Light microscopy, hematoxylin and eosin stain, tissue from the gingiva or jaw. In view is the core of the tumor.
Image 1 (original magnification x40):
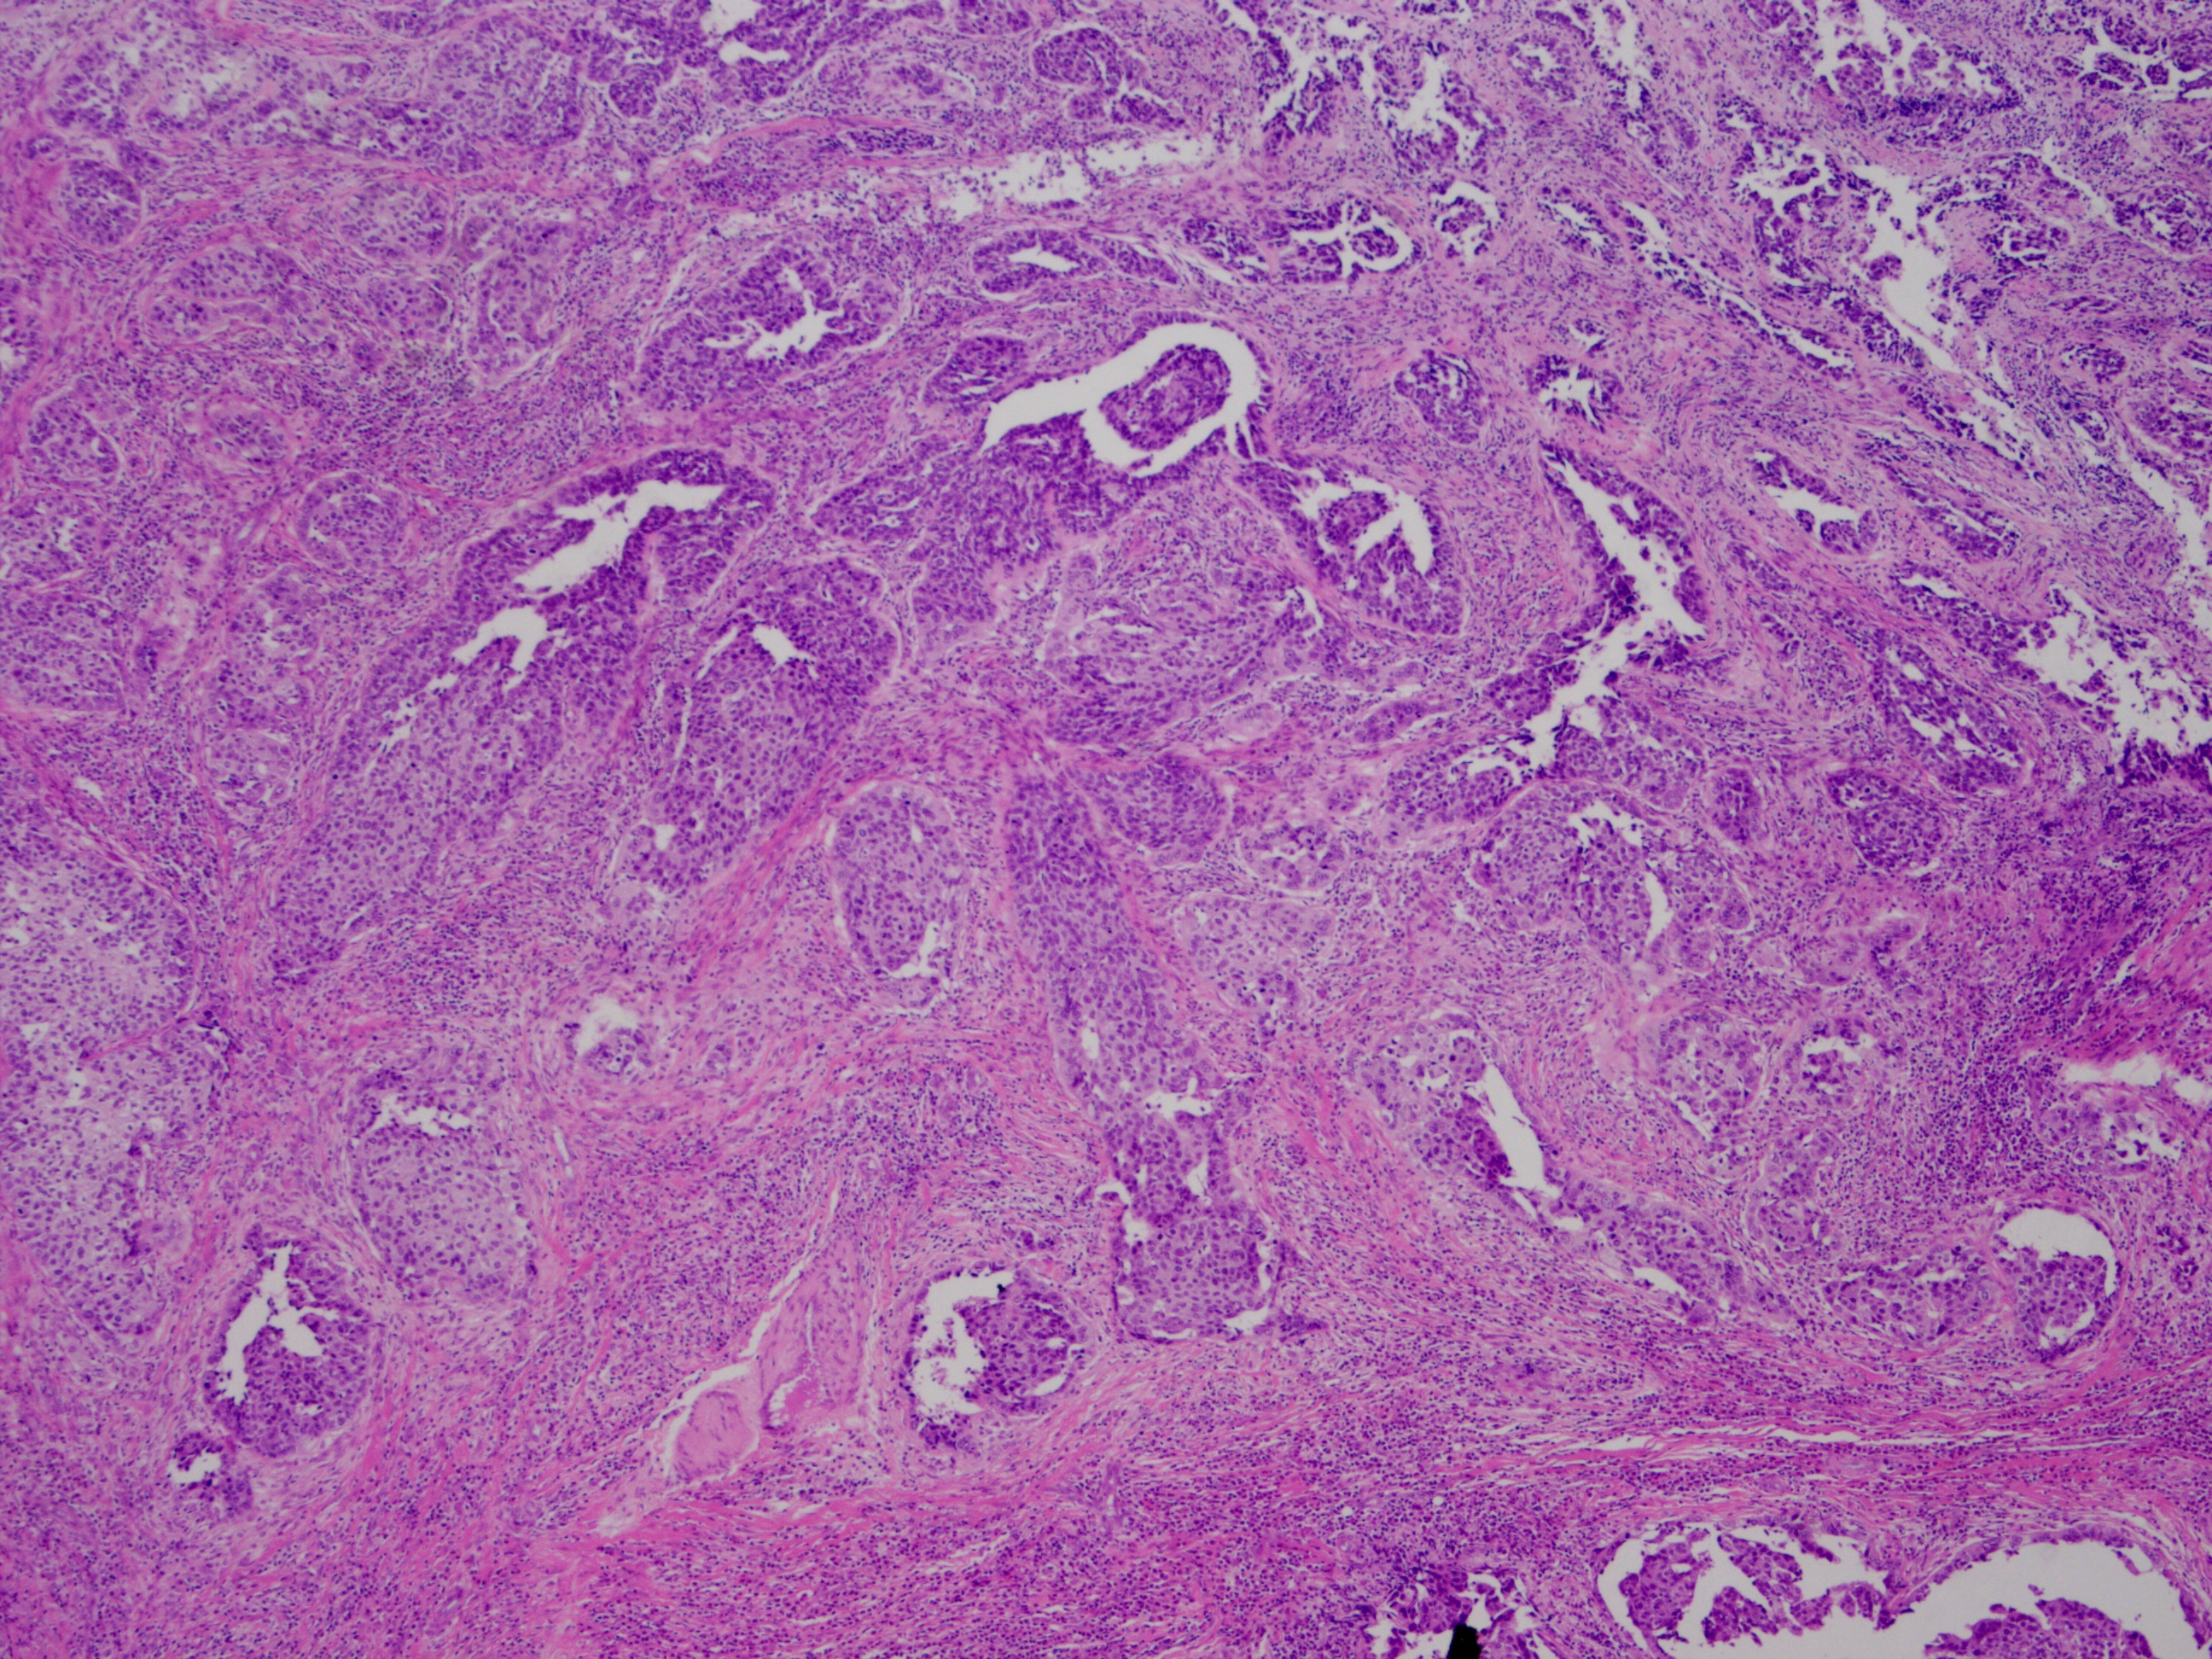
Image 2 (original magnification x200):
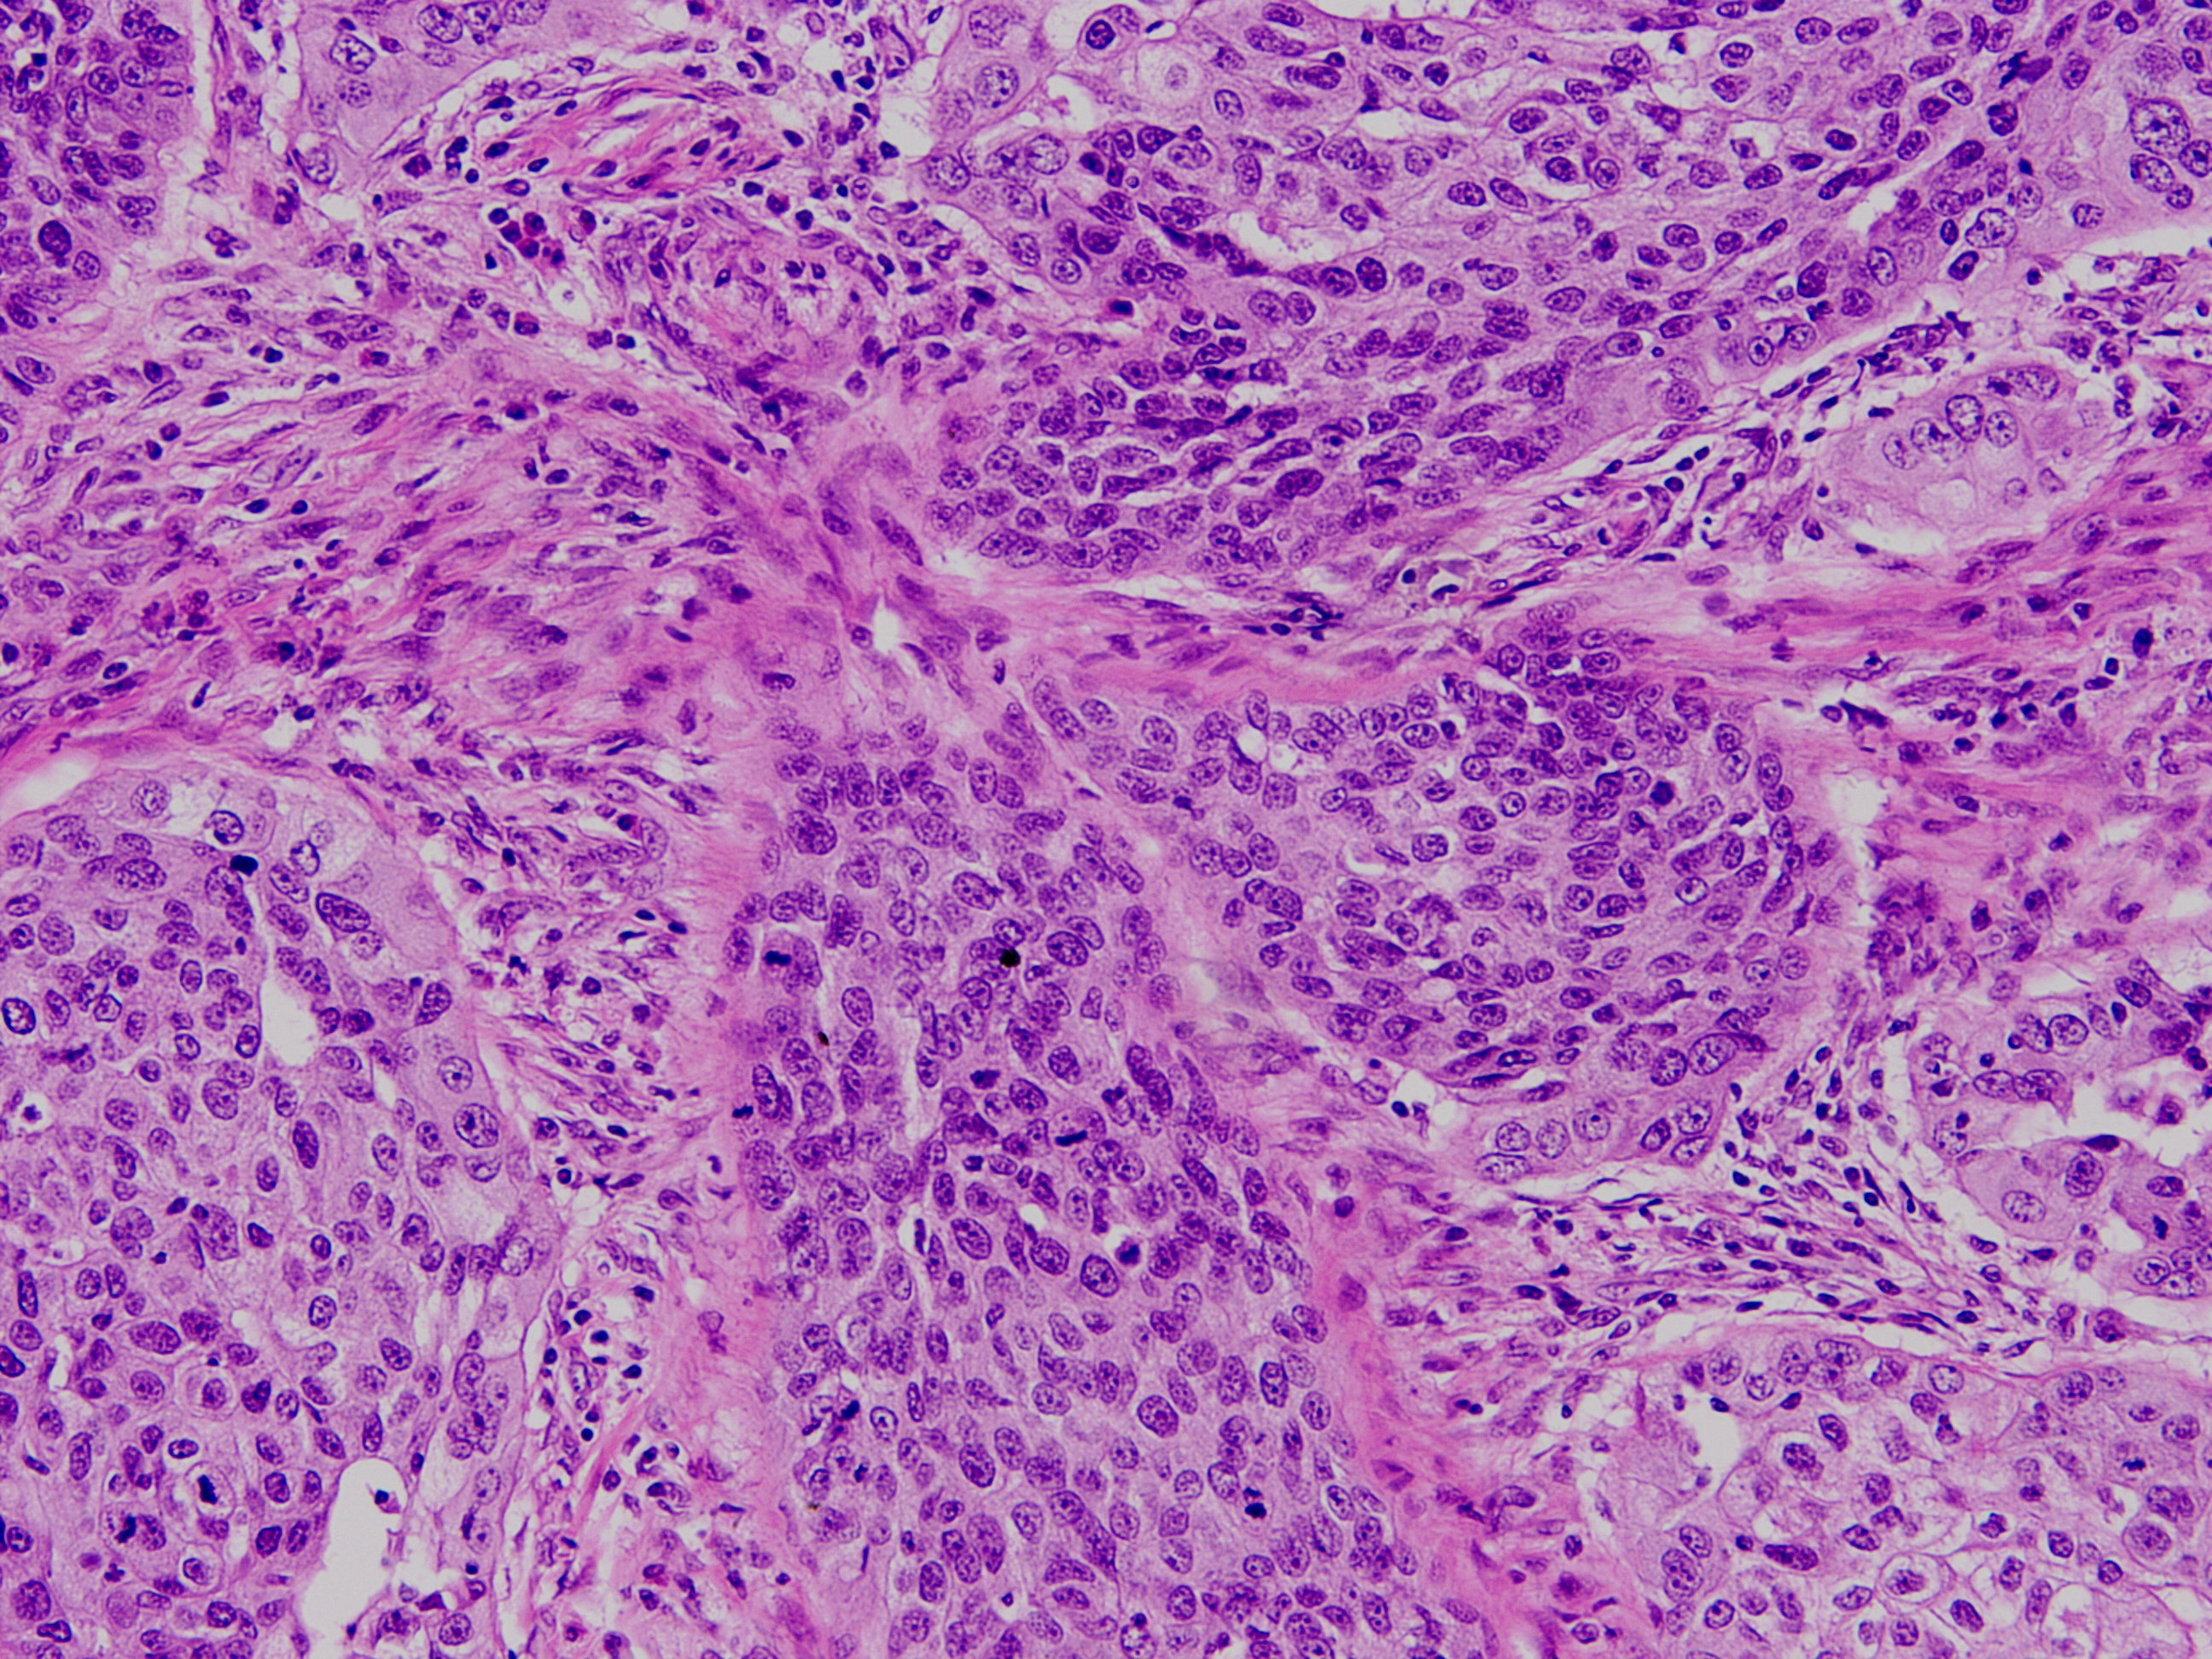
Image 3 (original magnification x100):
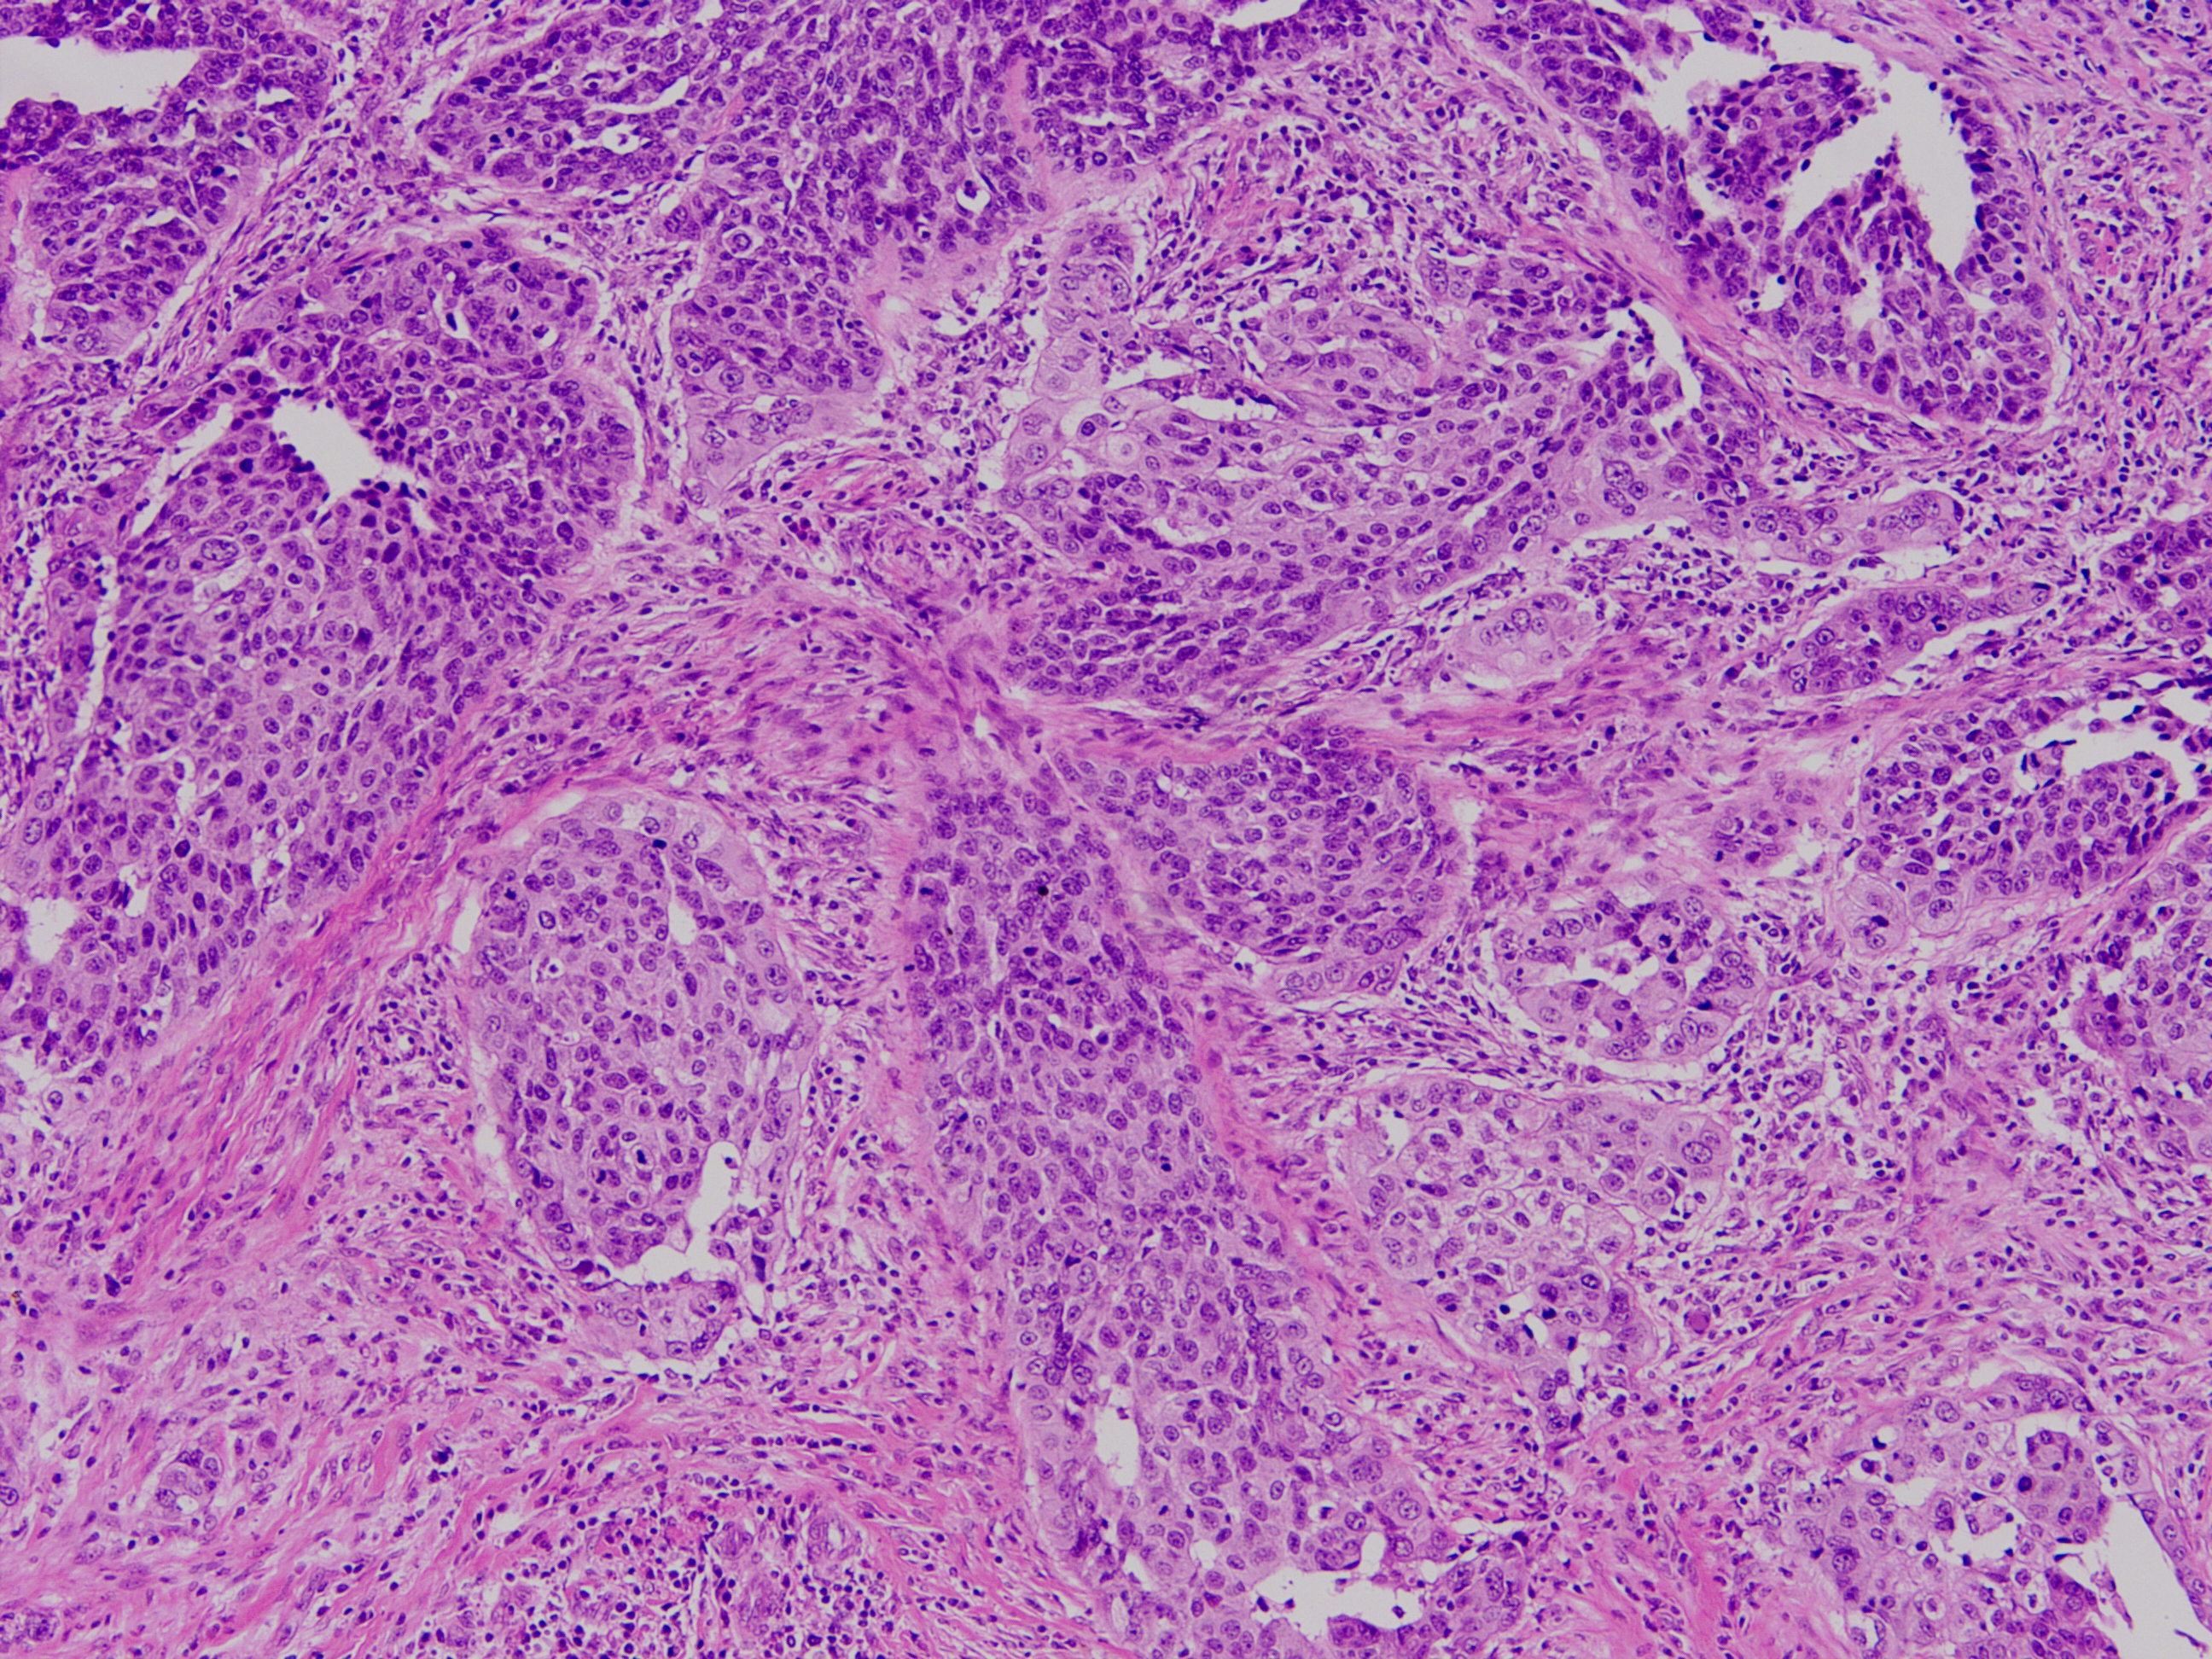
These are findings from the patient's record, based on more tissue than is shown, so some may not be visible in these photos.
The recorded diagnosis is squamous cell carcinoma (SCC), moderately differentiated. The record shows no vascular invasion, perineural invasion or lymph node metastasis. The record gives the resection margin as clear of tumor.